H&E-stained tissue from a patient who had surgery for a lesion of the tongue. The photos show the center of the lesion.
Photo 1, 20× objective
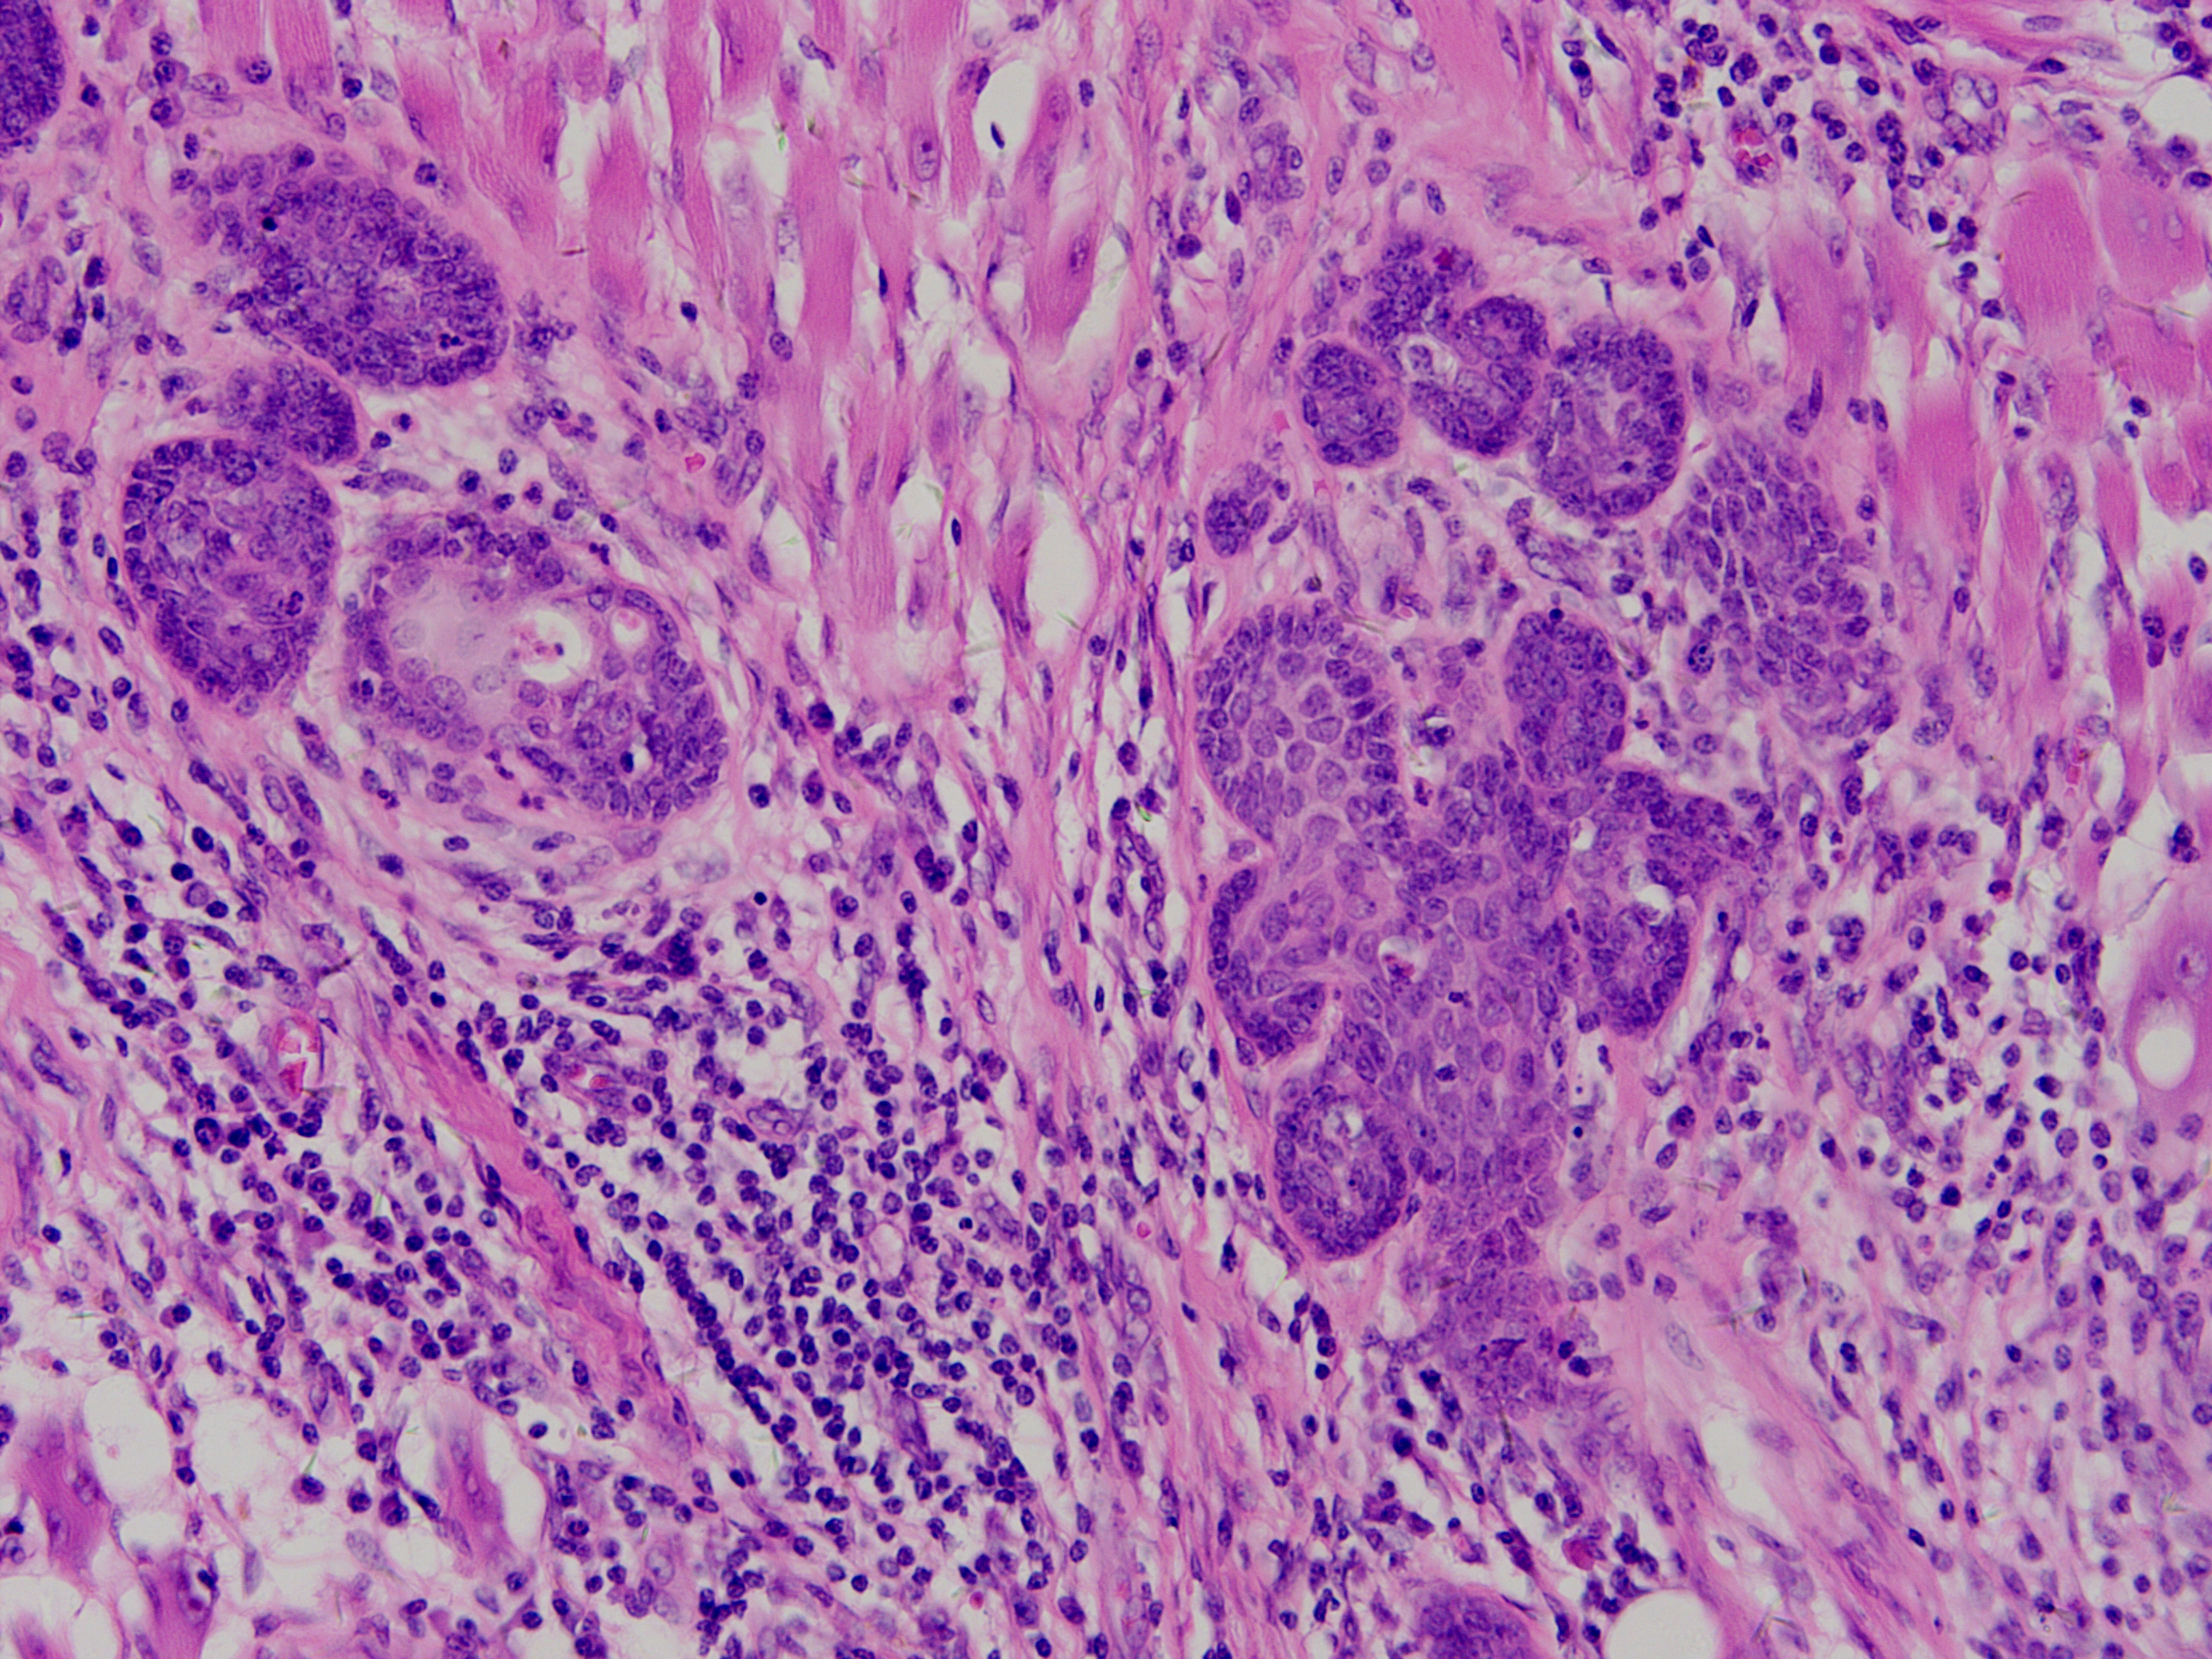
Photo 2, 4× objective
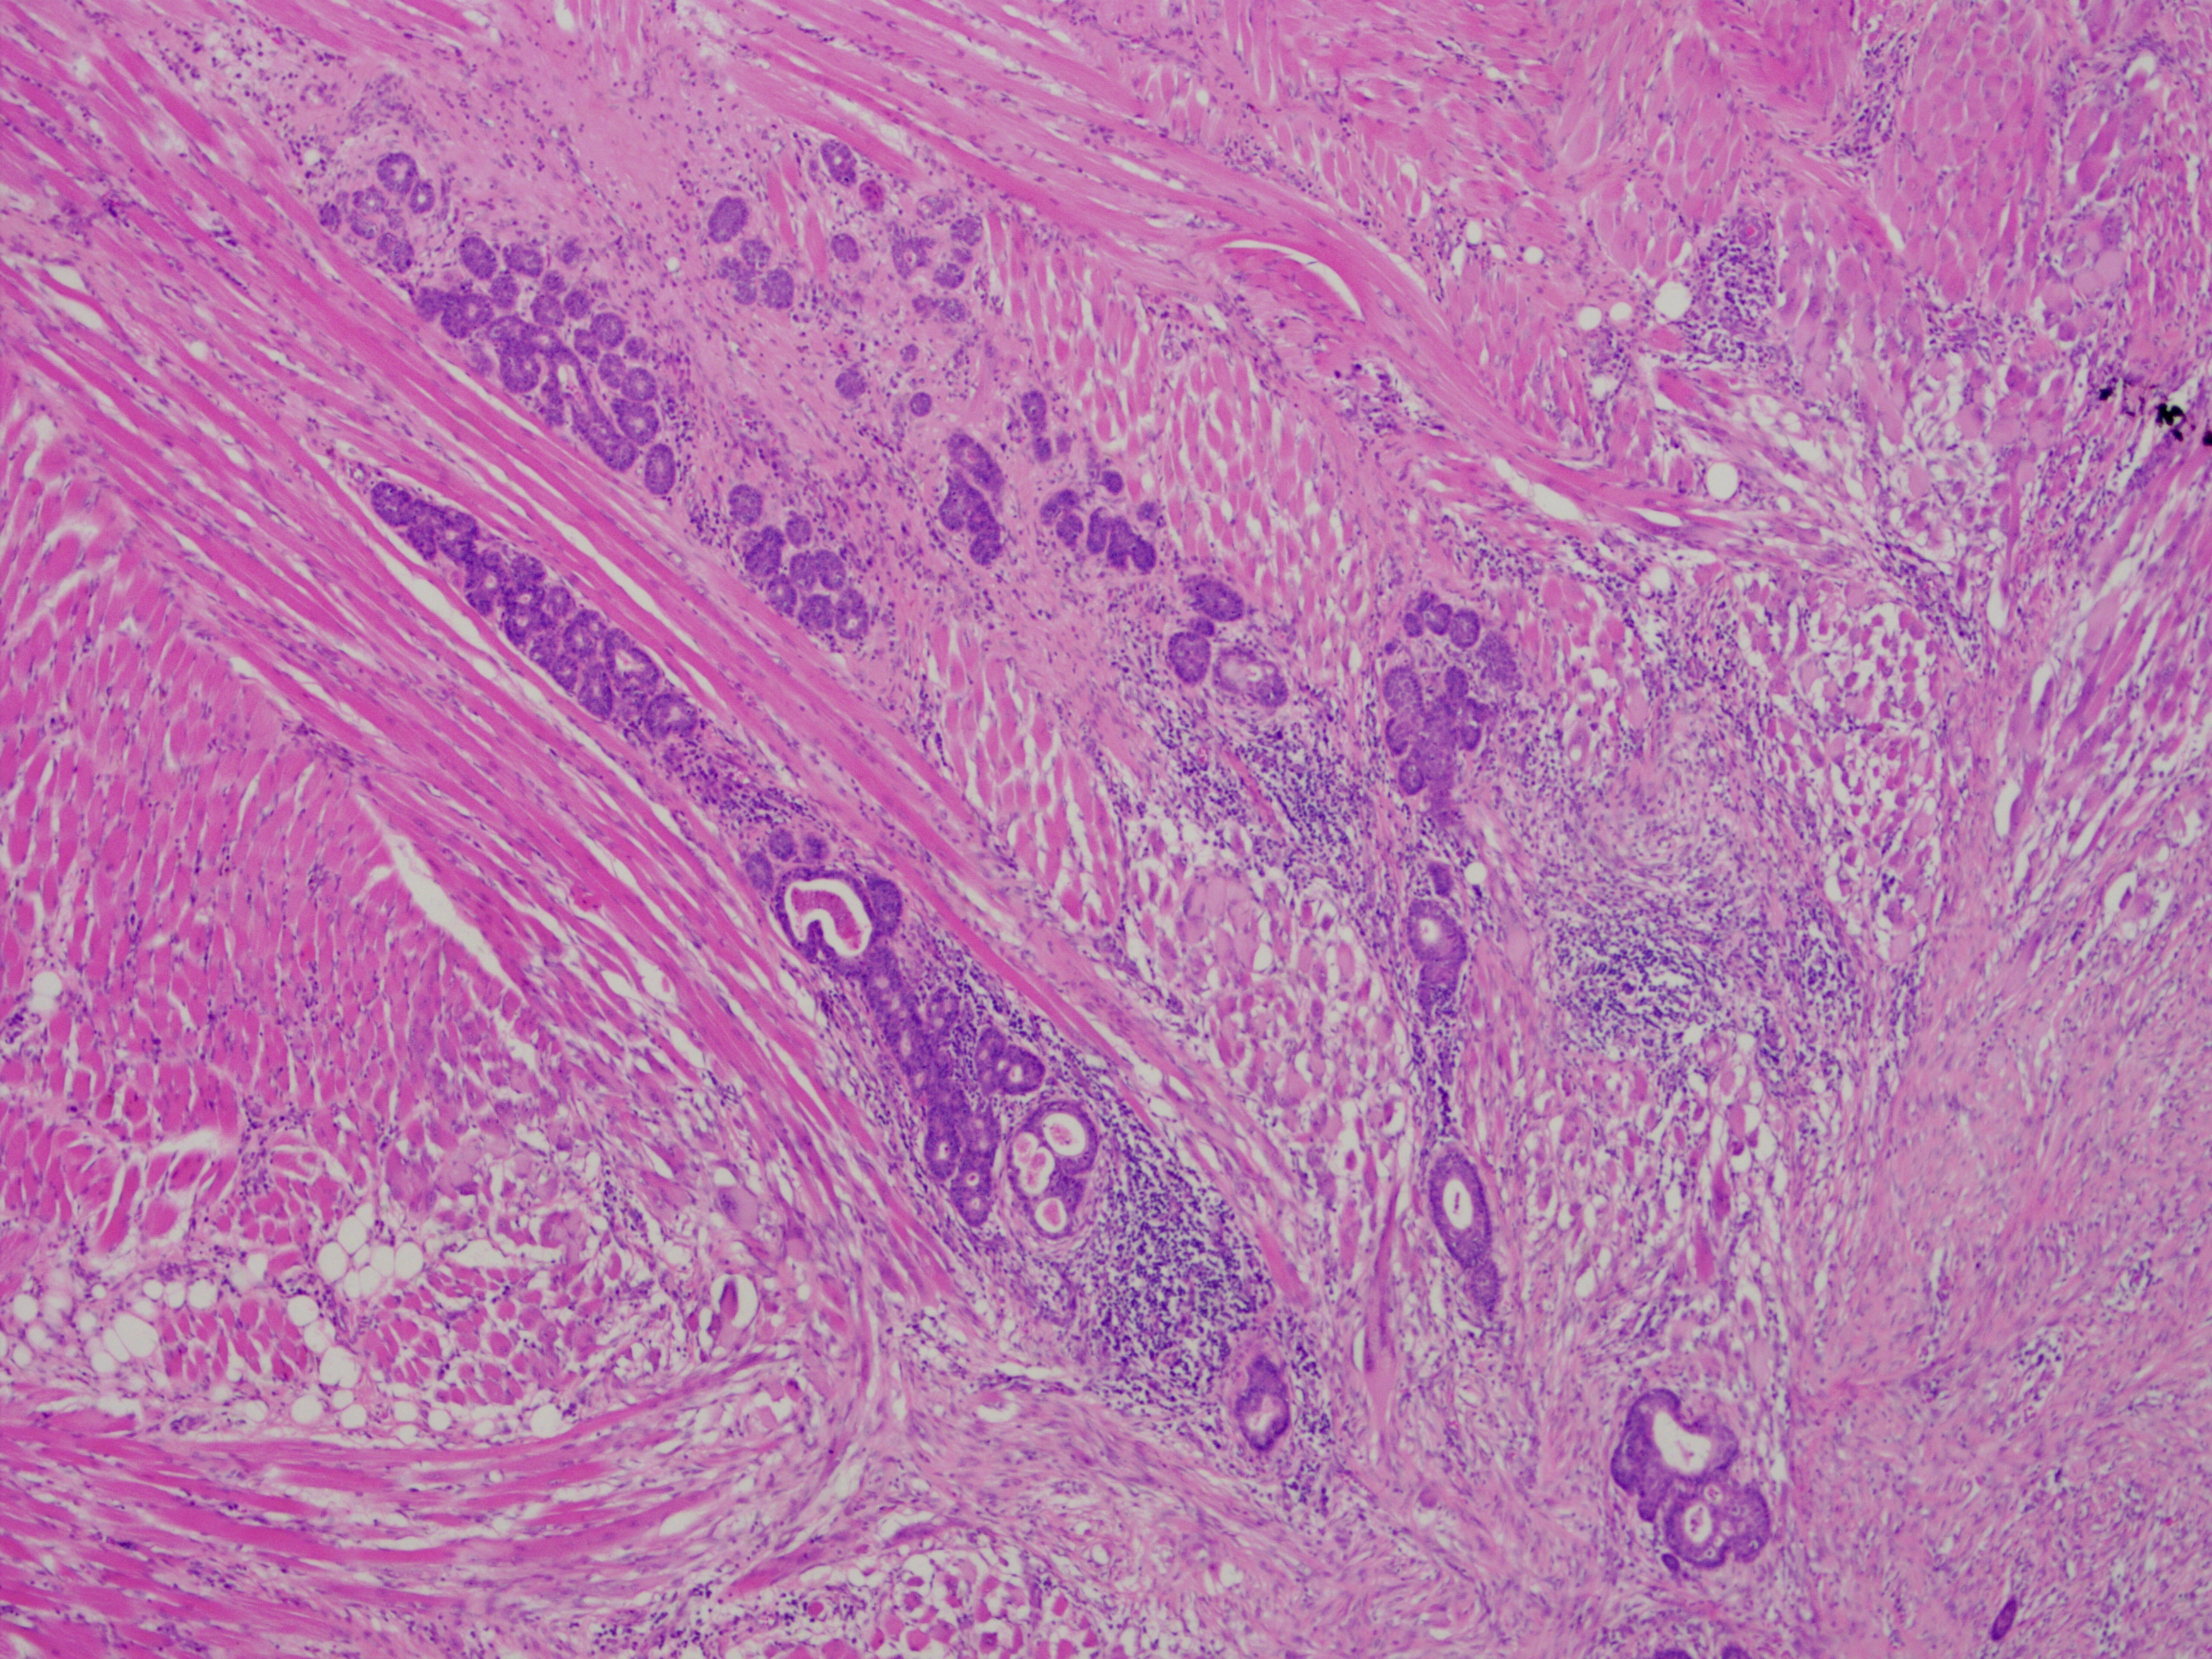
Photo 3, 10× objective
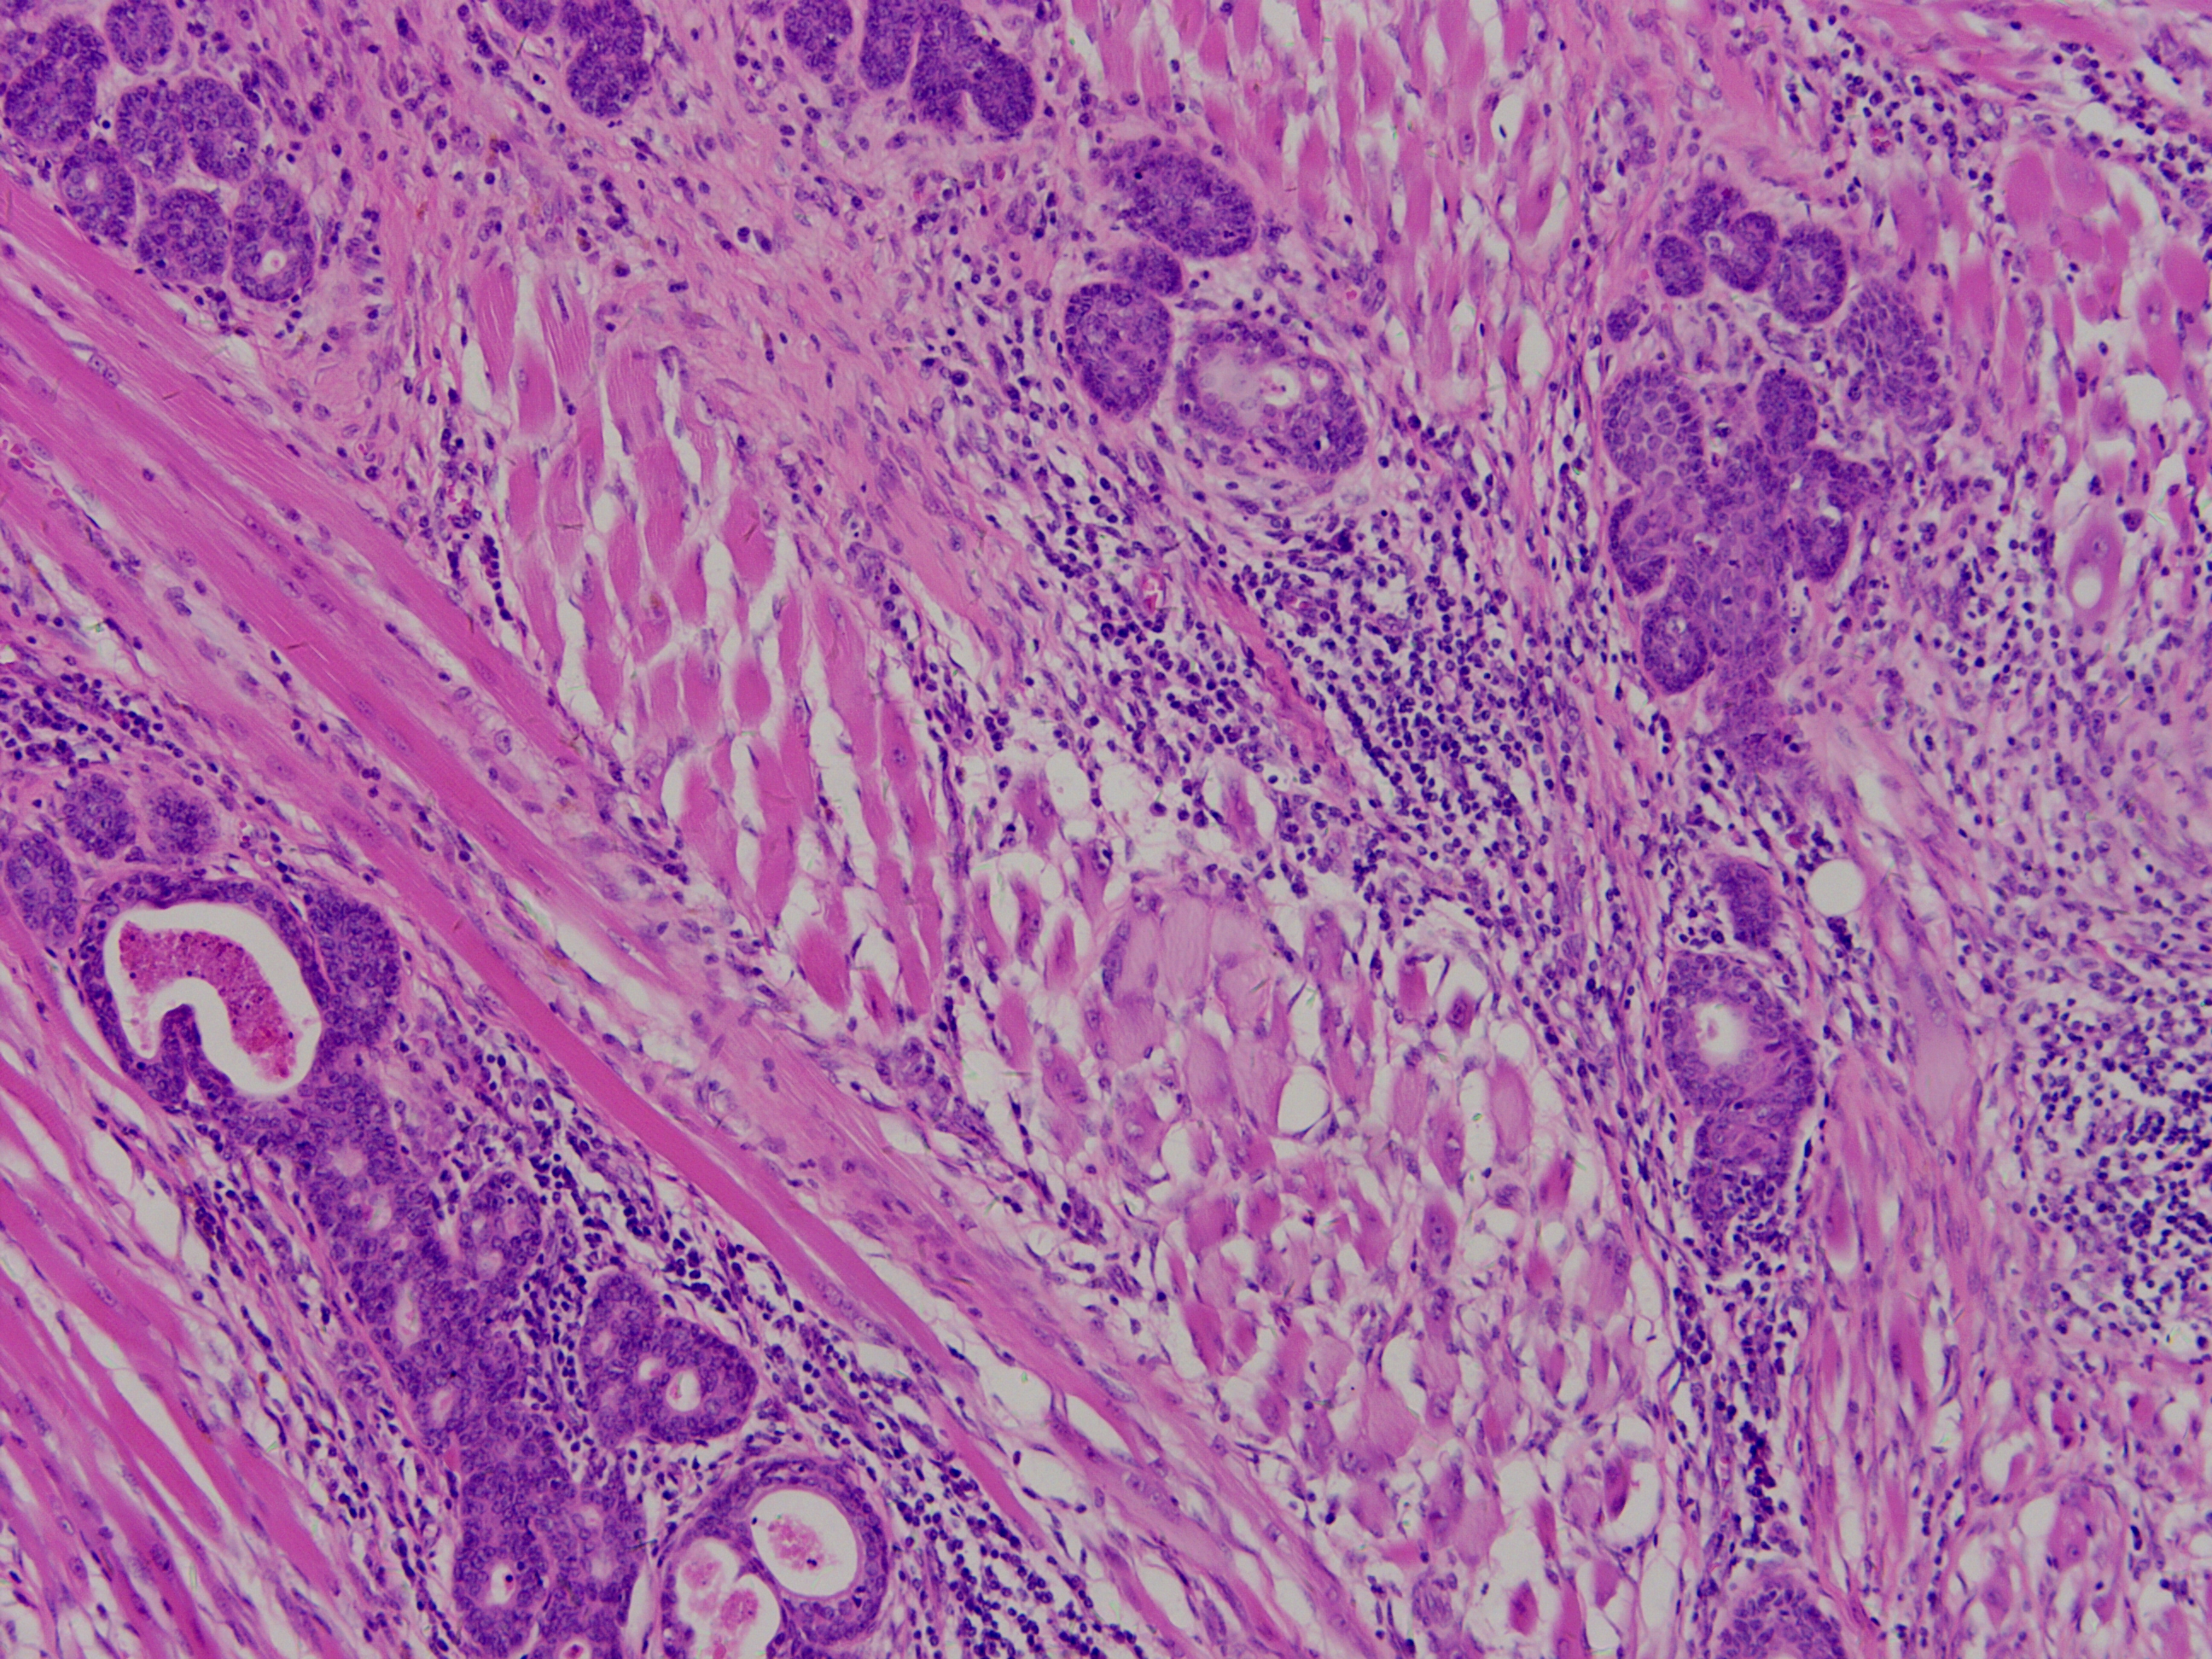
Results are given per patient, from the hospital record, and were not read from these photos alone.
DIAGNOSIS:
Squamous cell carcinoma (SCC), moderately differentiated.
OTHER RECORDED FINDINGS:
No evidence of vascular invasion, perineural invasion (PNI) or regional lymph node metastasis is recorded. The resection margin was recorded as negative.